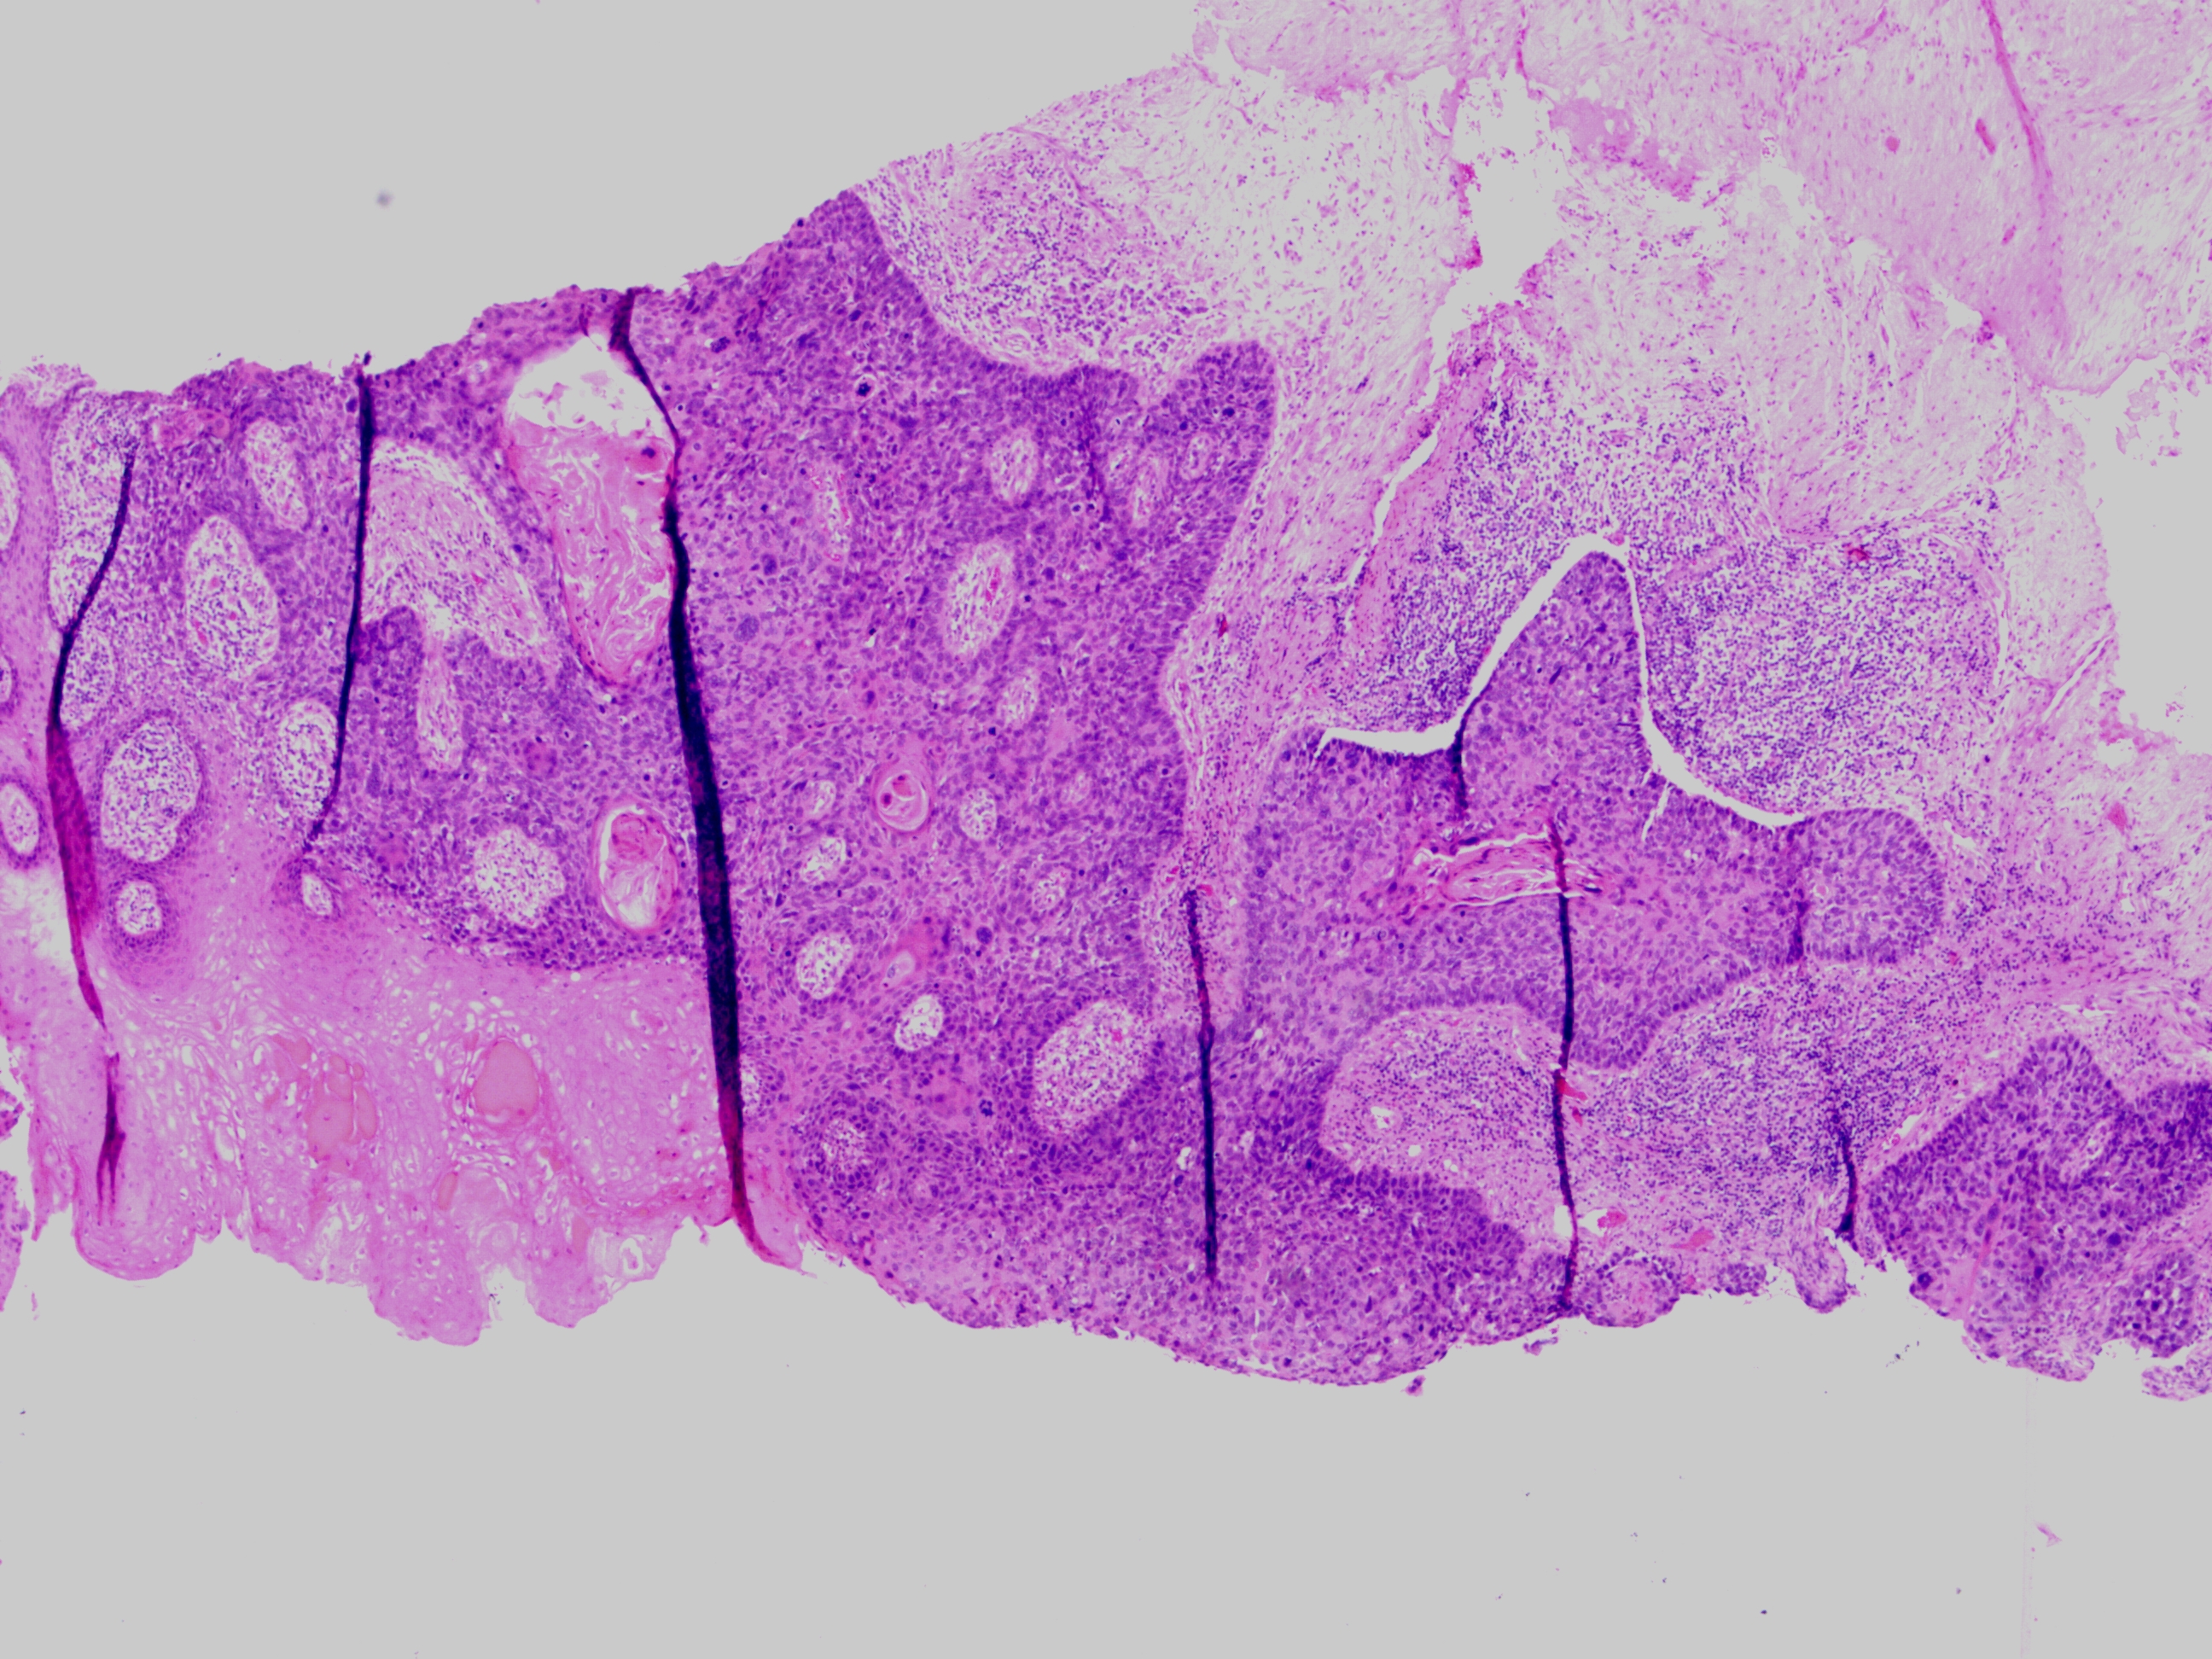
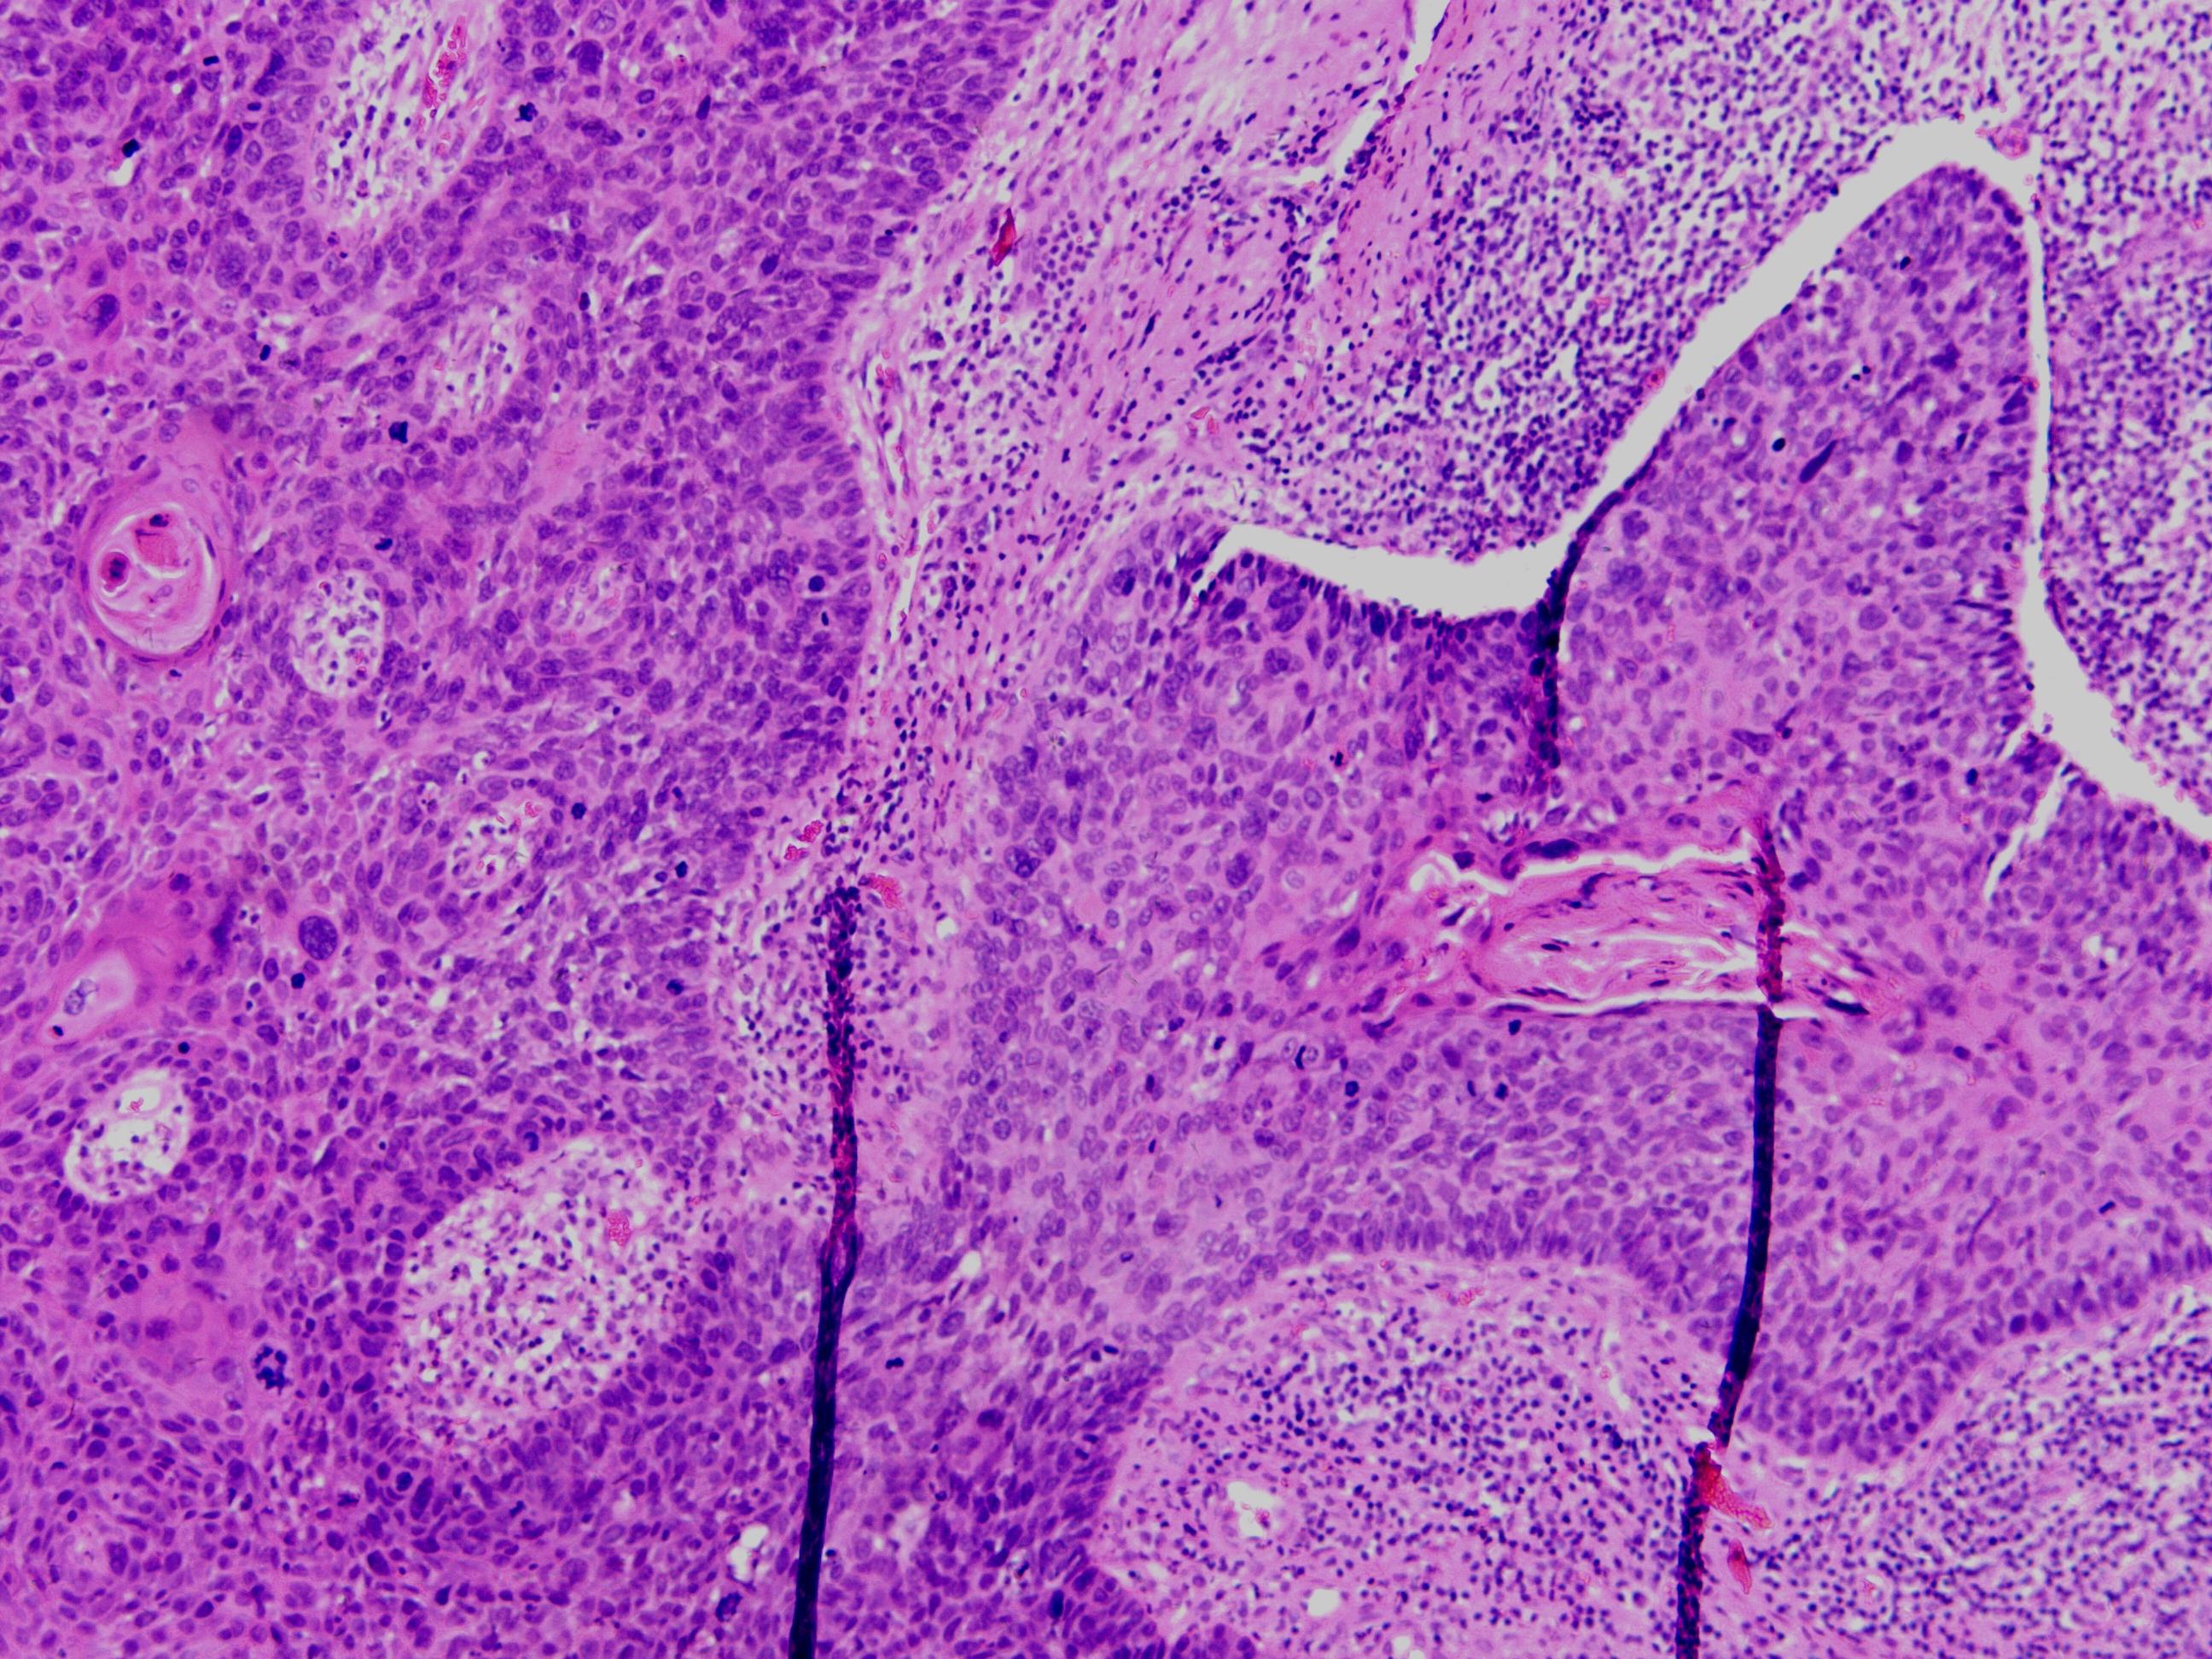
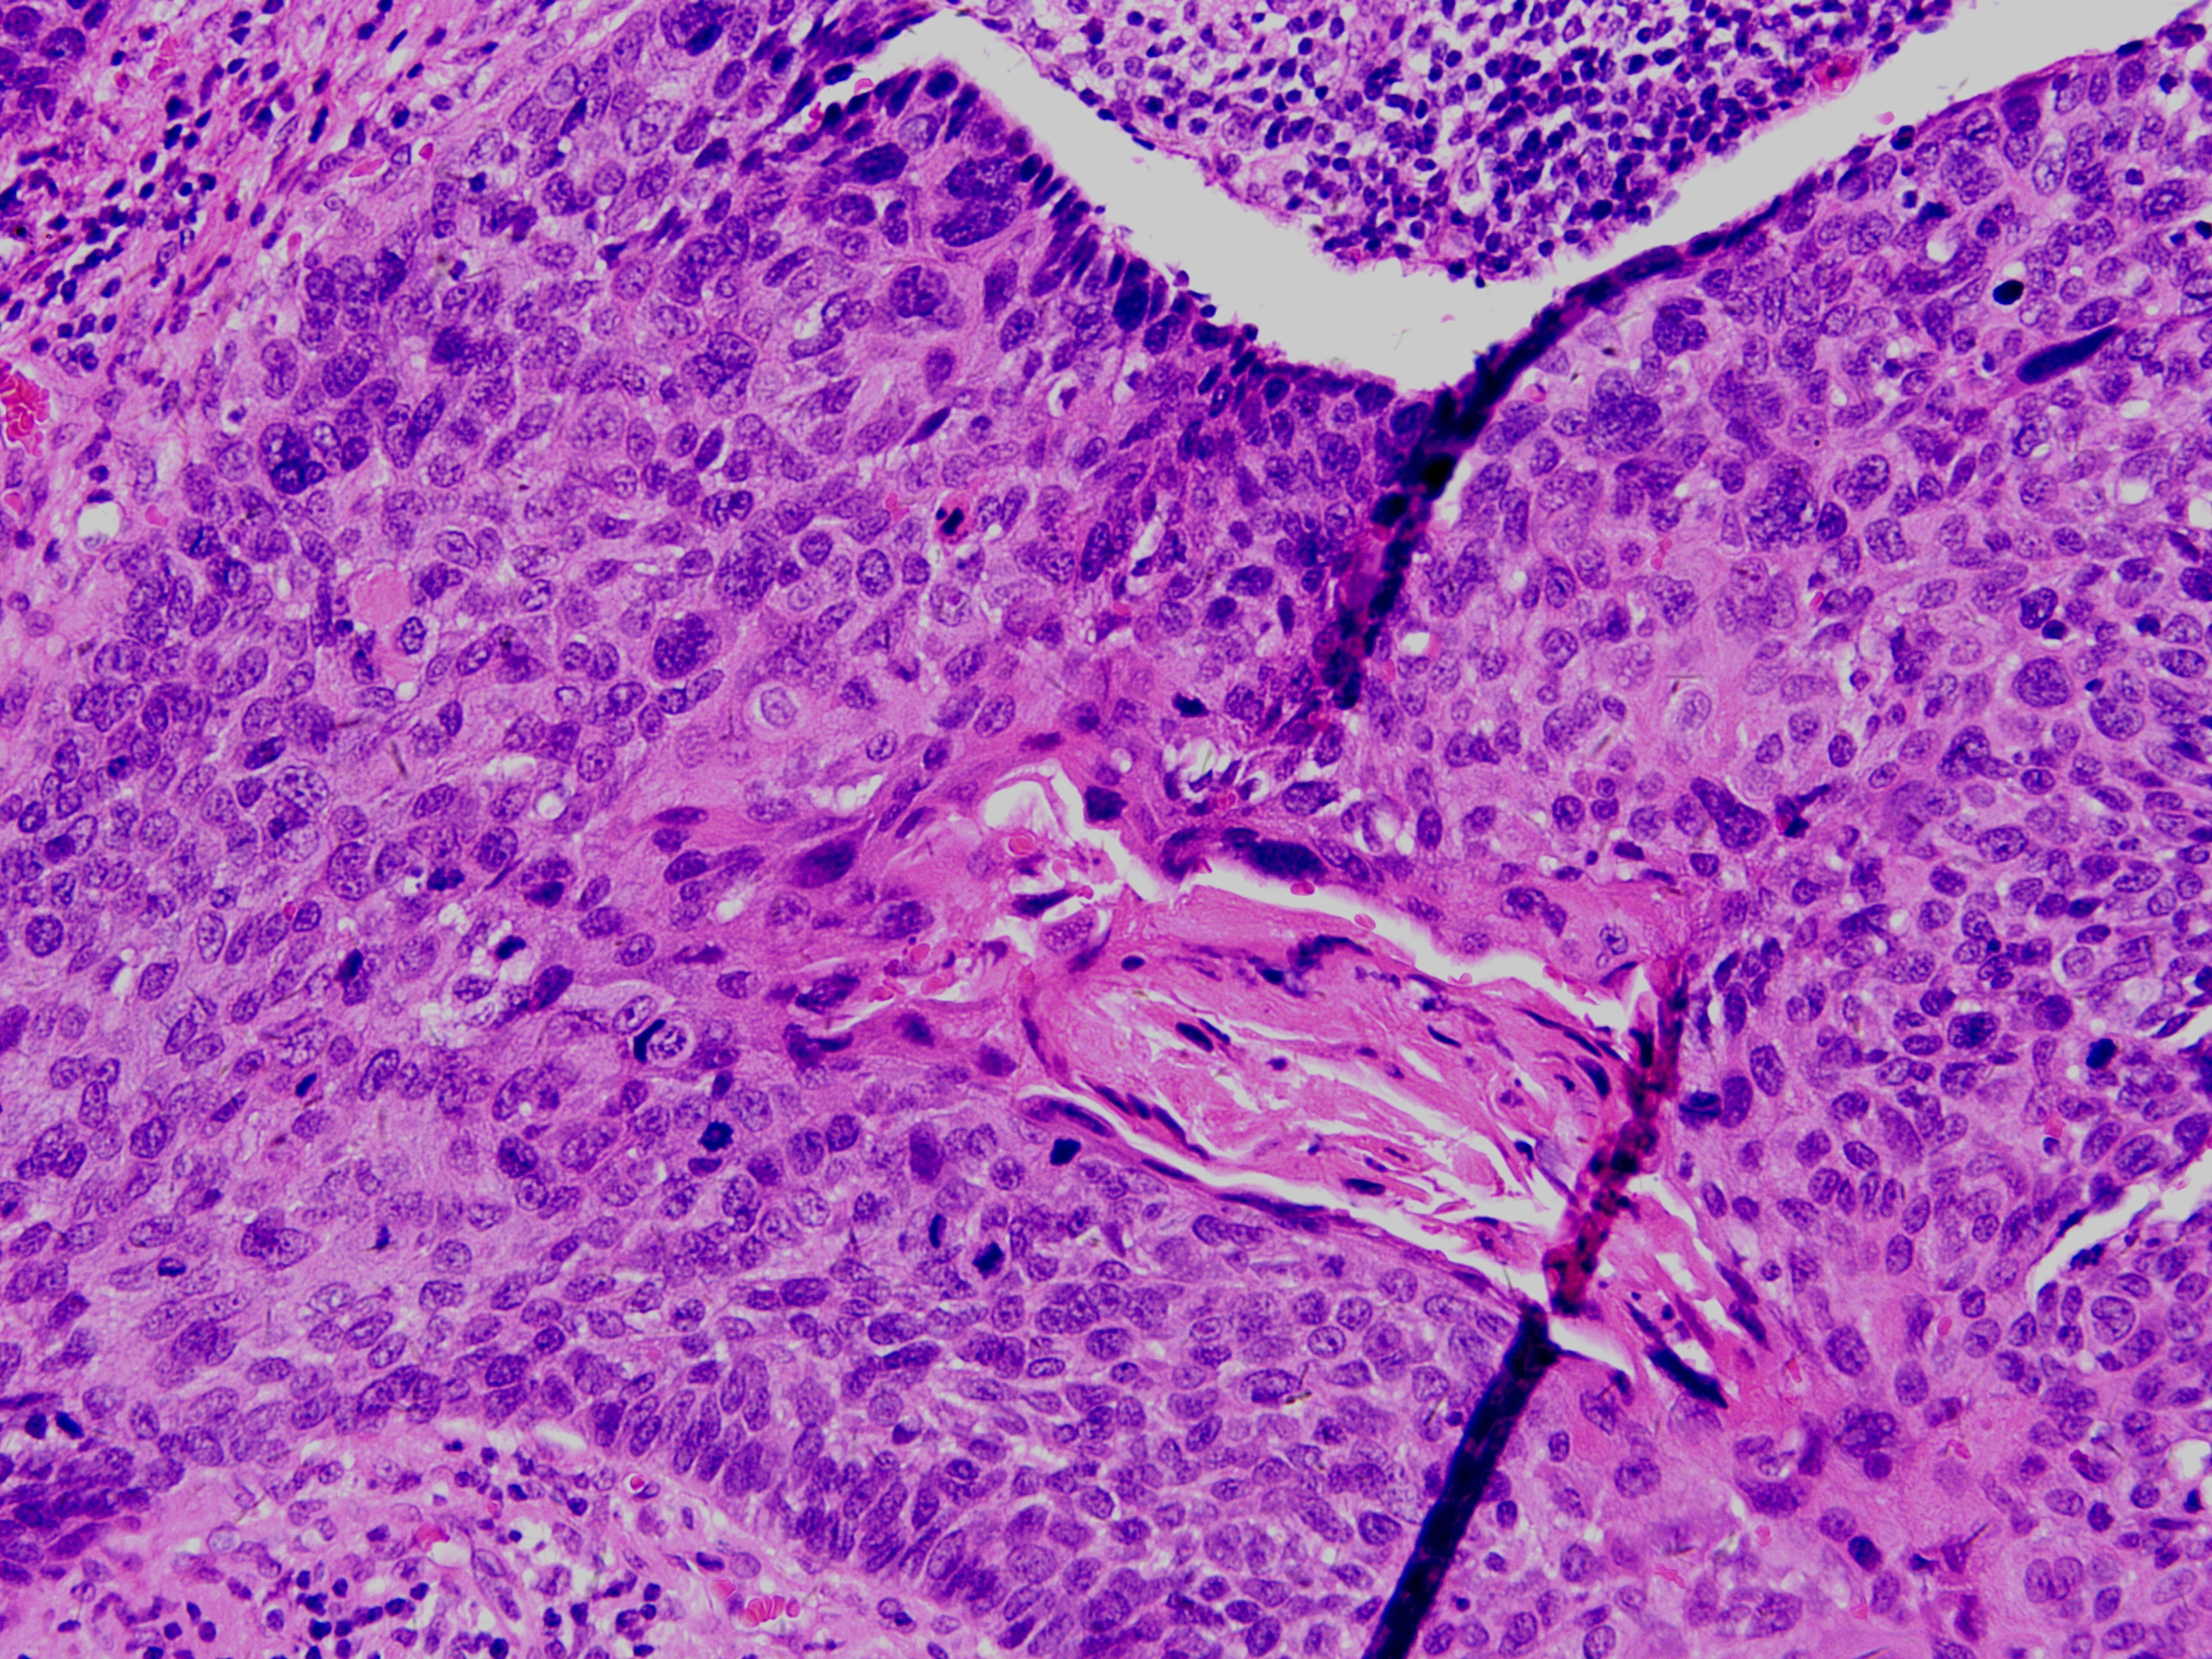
Histology of a lesion of the tongue (H&E). The pathologist photographed the lesion at total magnifications of 40×, 100× and 200×, in that order.
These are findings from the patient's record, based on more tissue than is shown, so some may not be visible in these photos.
The diagnosis is moderately differentiated squamous cell carcinoma of the tongue. No evidence of perineural invasion (PNI), vascular invasion or regional lymph node metastasis is recorded. The record gives the resection margin as clear of tumor.